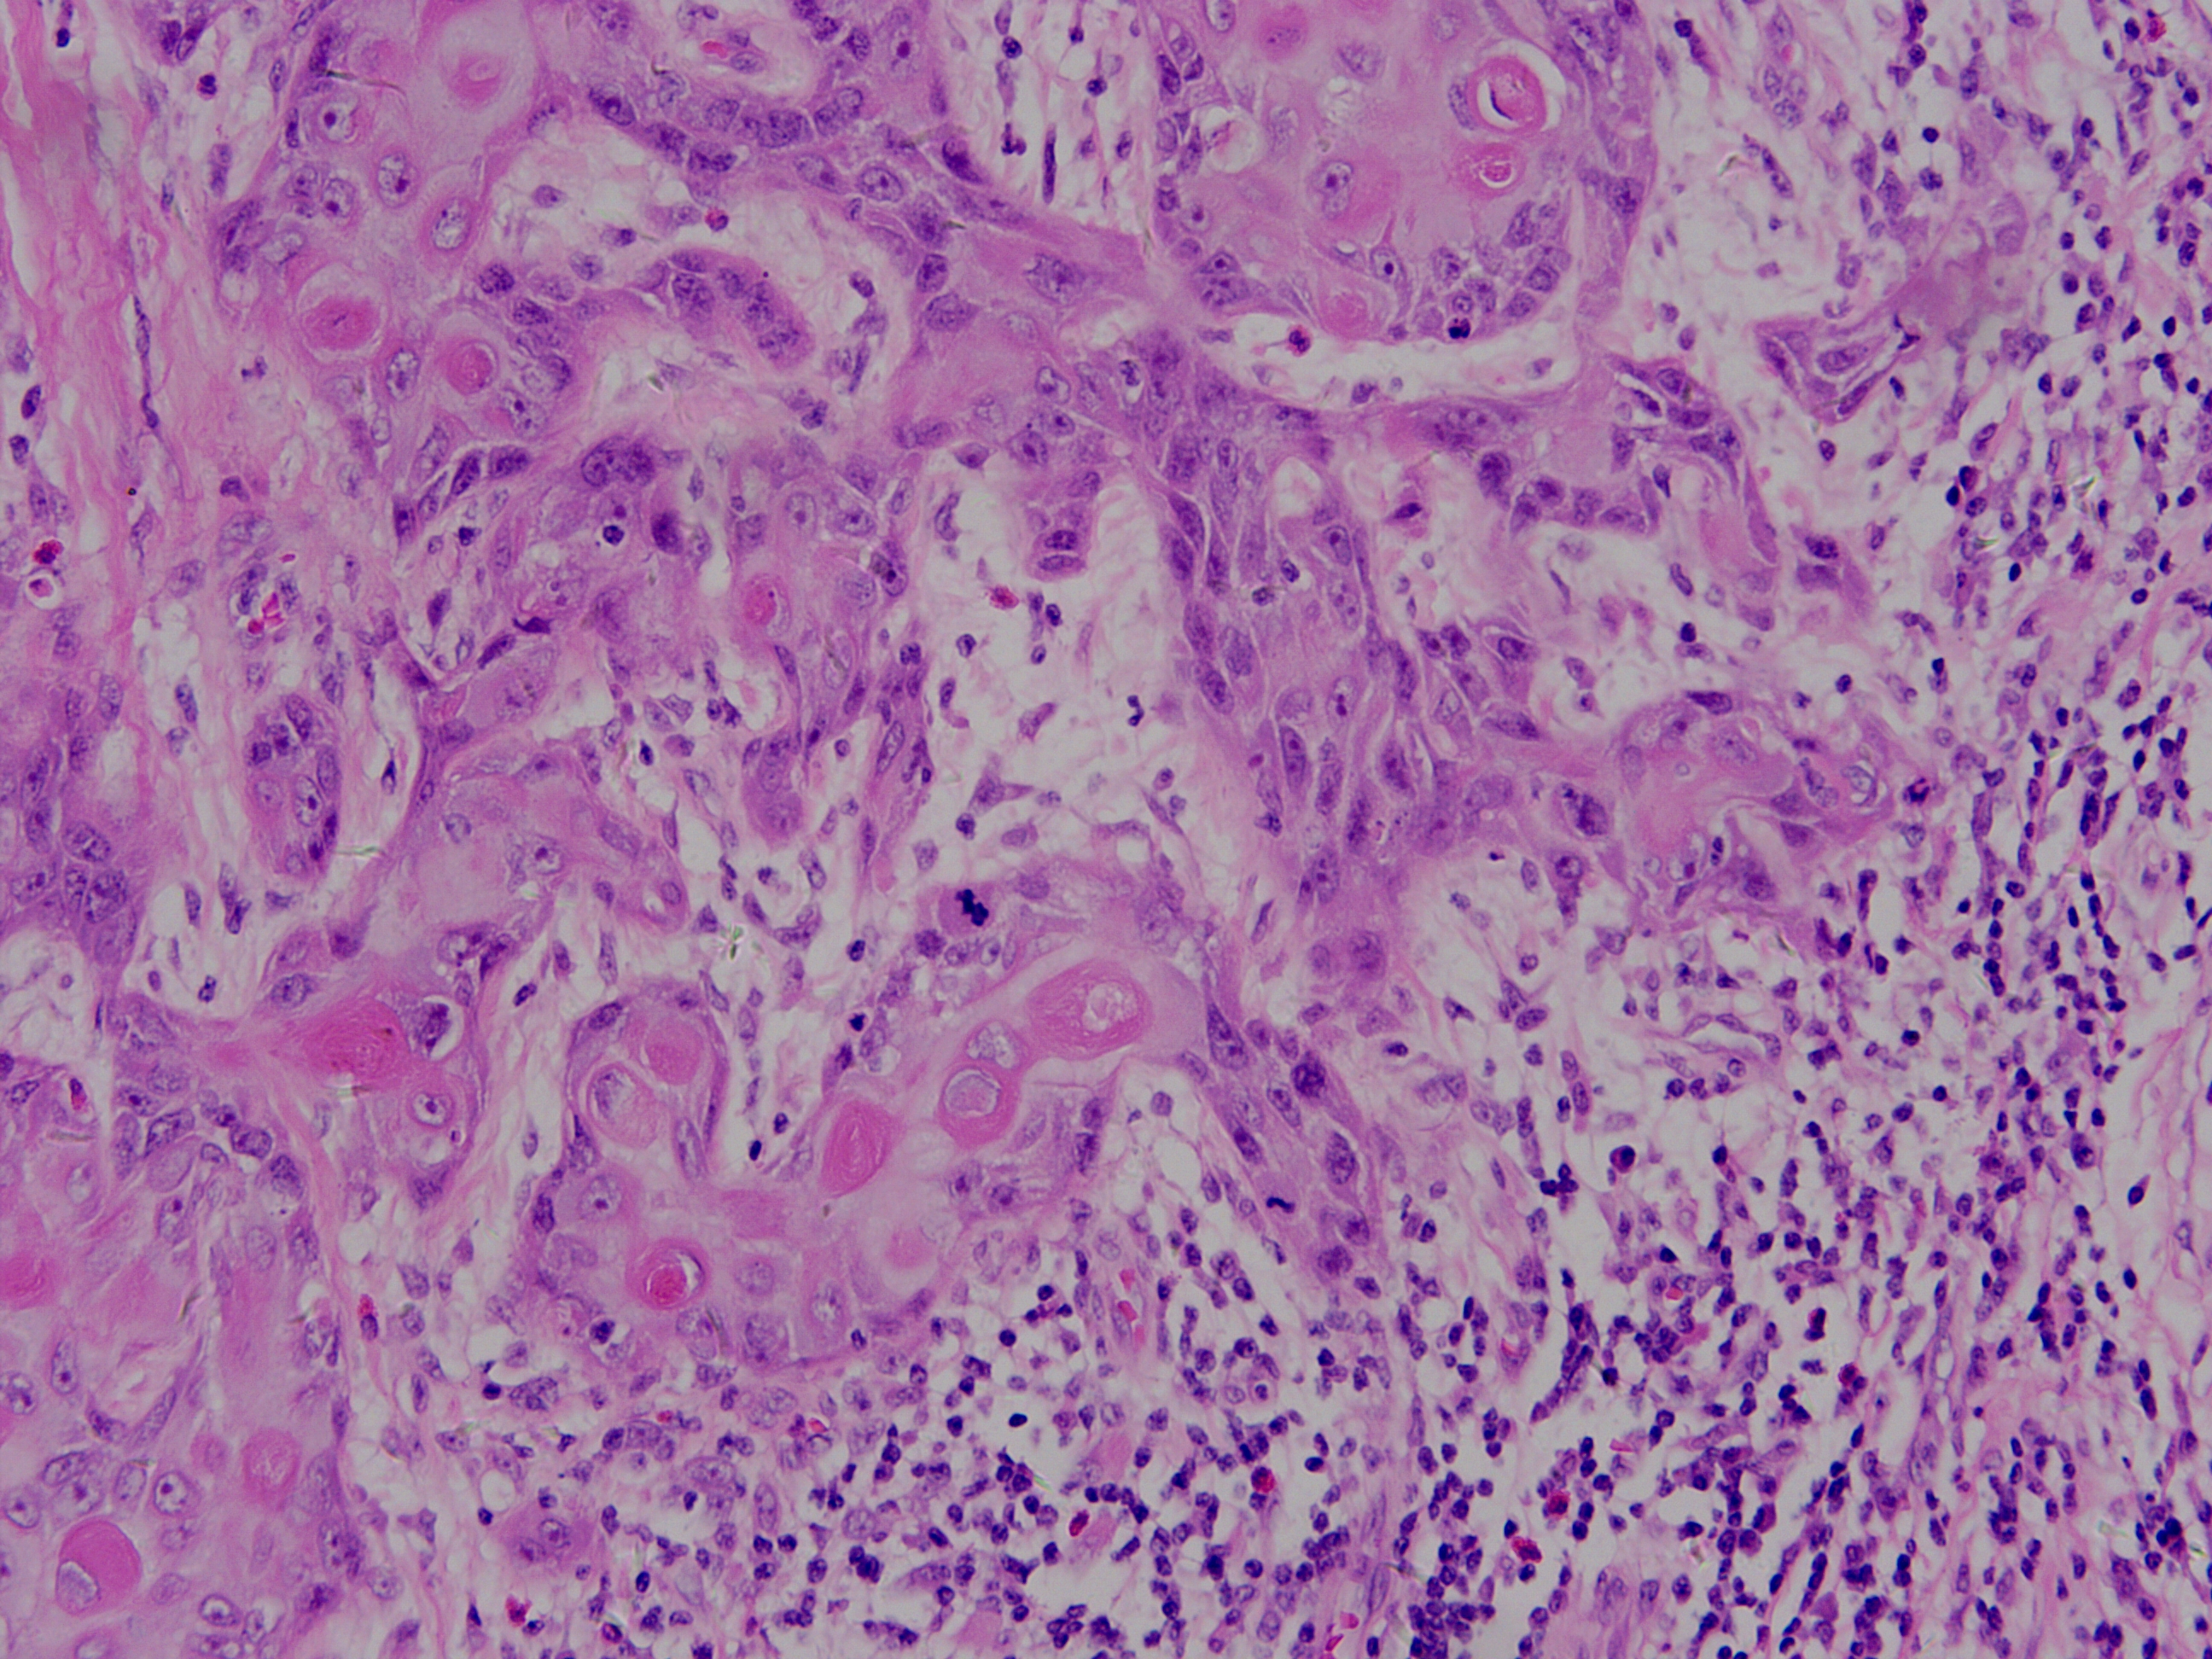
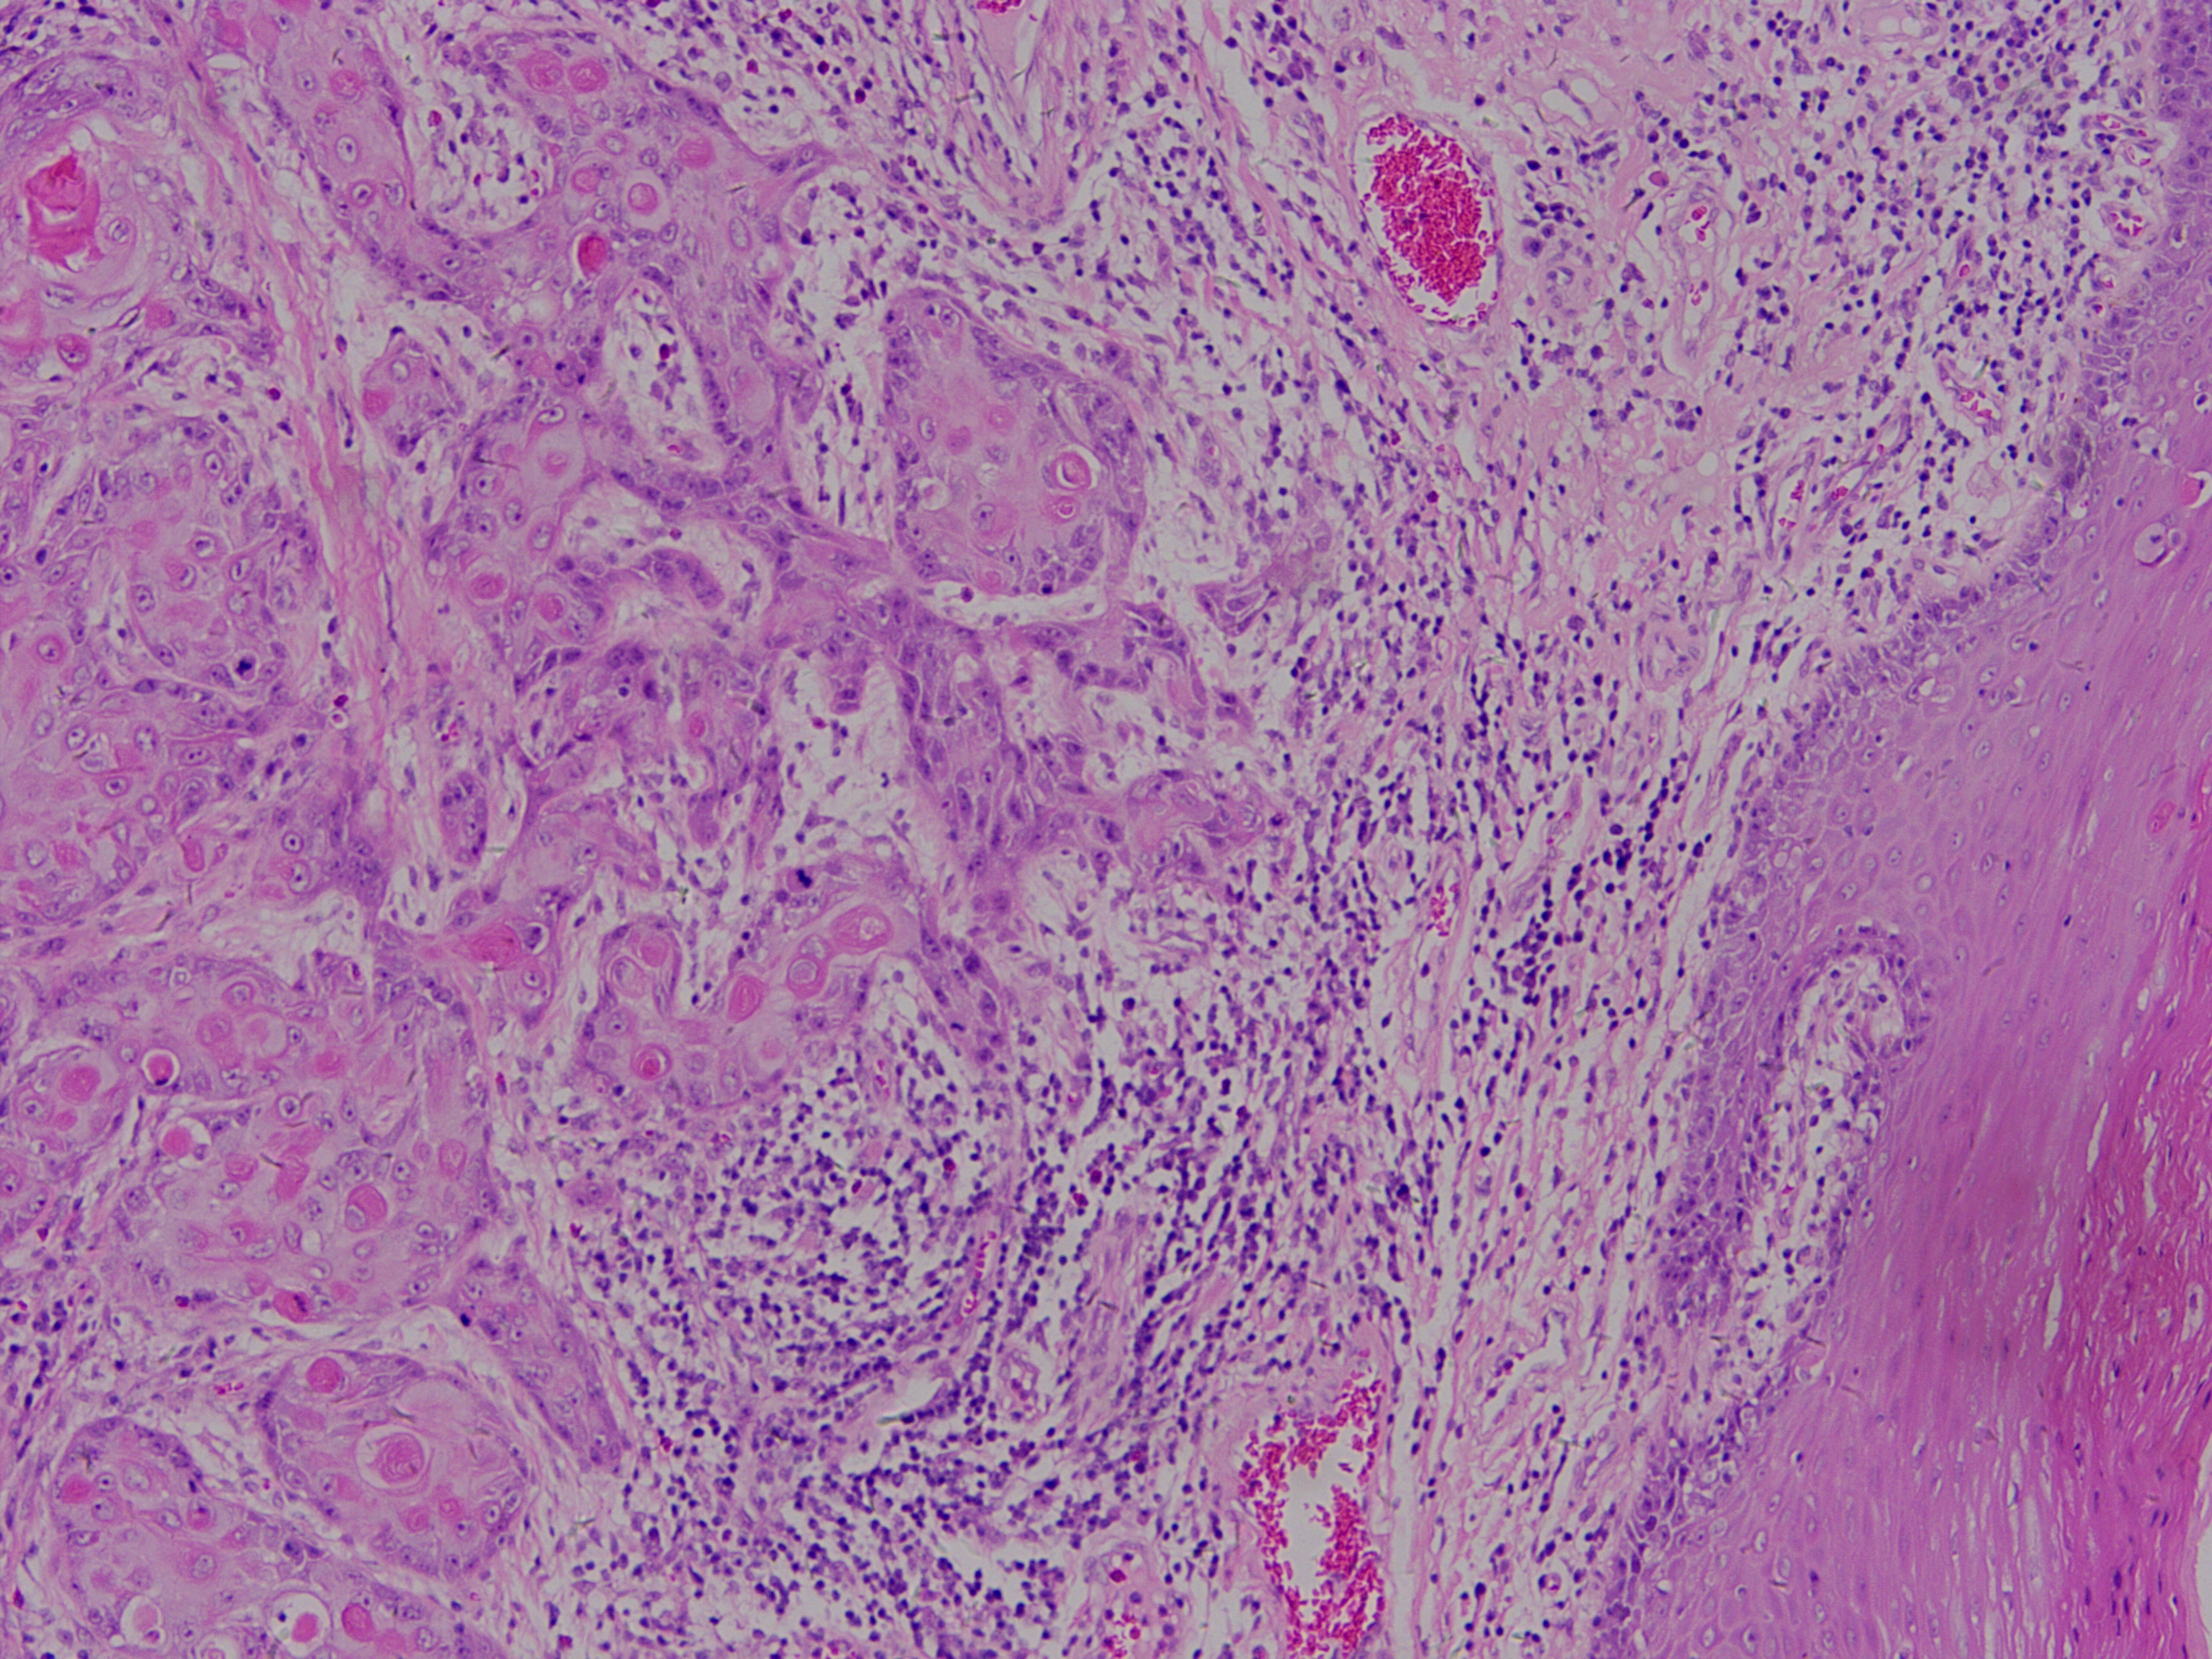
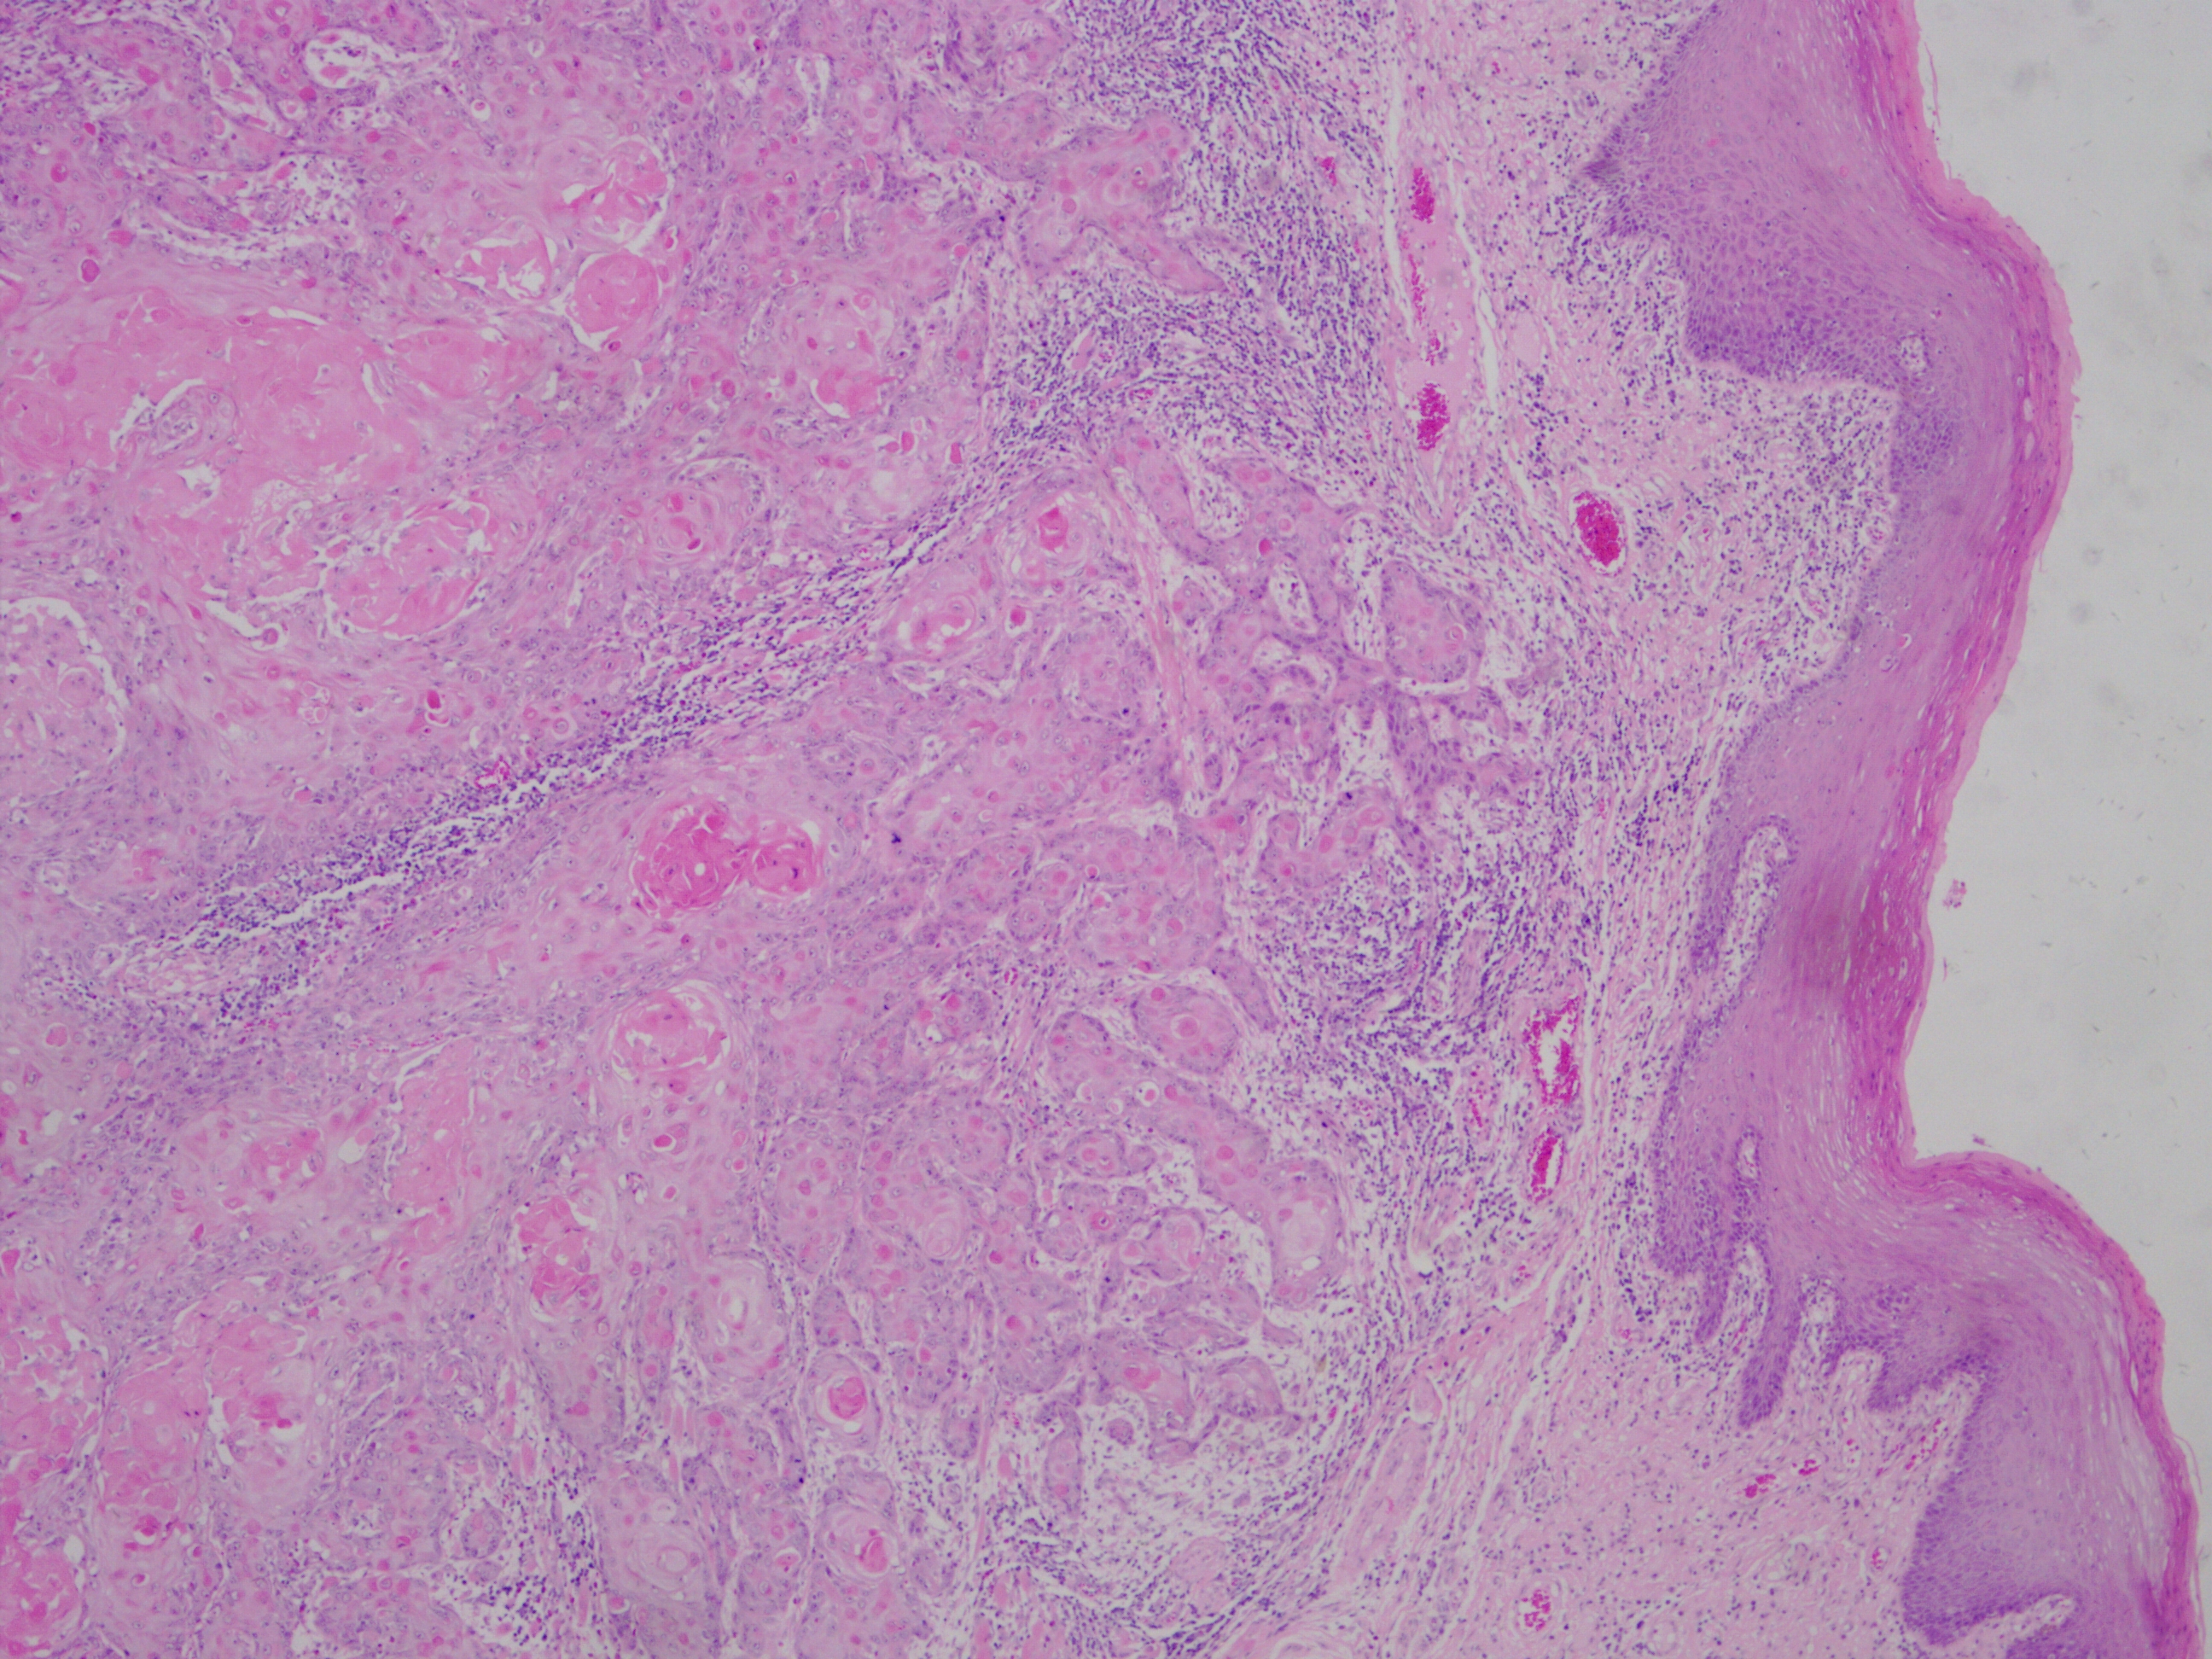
Light microscopy, hematoxylin and eosin stain, tissue from the tongue. In view is the tumor at ×200, ×100 and ×40, in that order.
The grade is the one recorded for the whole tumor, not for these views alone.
{
  "diagnosis": "squamous cell carcinoma",
  "differentiation": "well differentiated"
}